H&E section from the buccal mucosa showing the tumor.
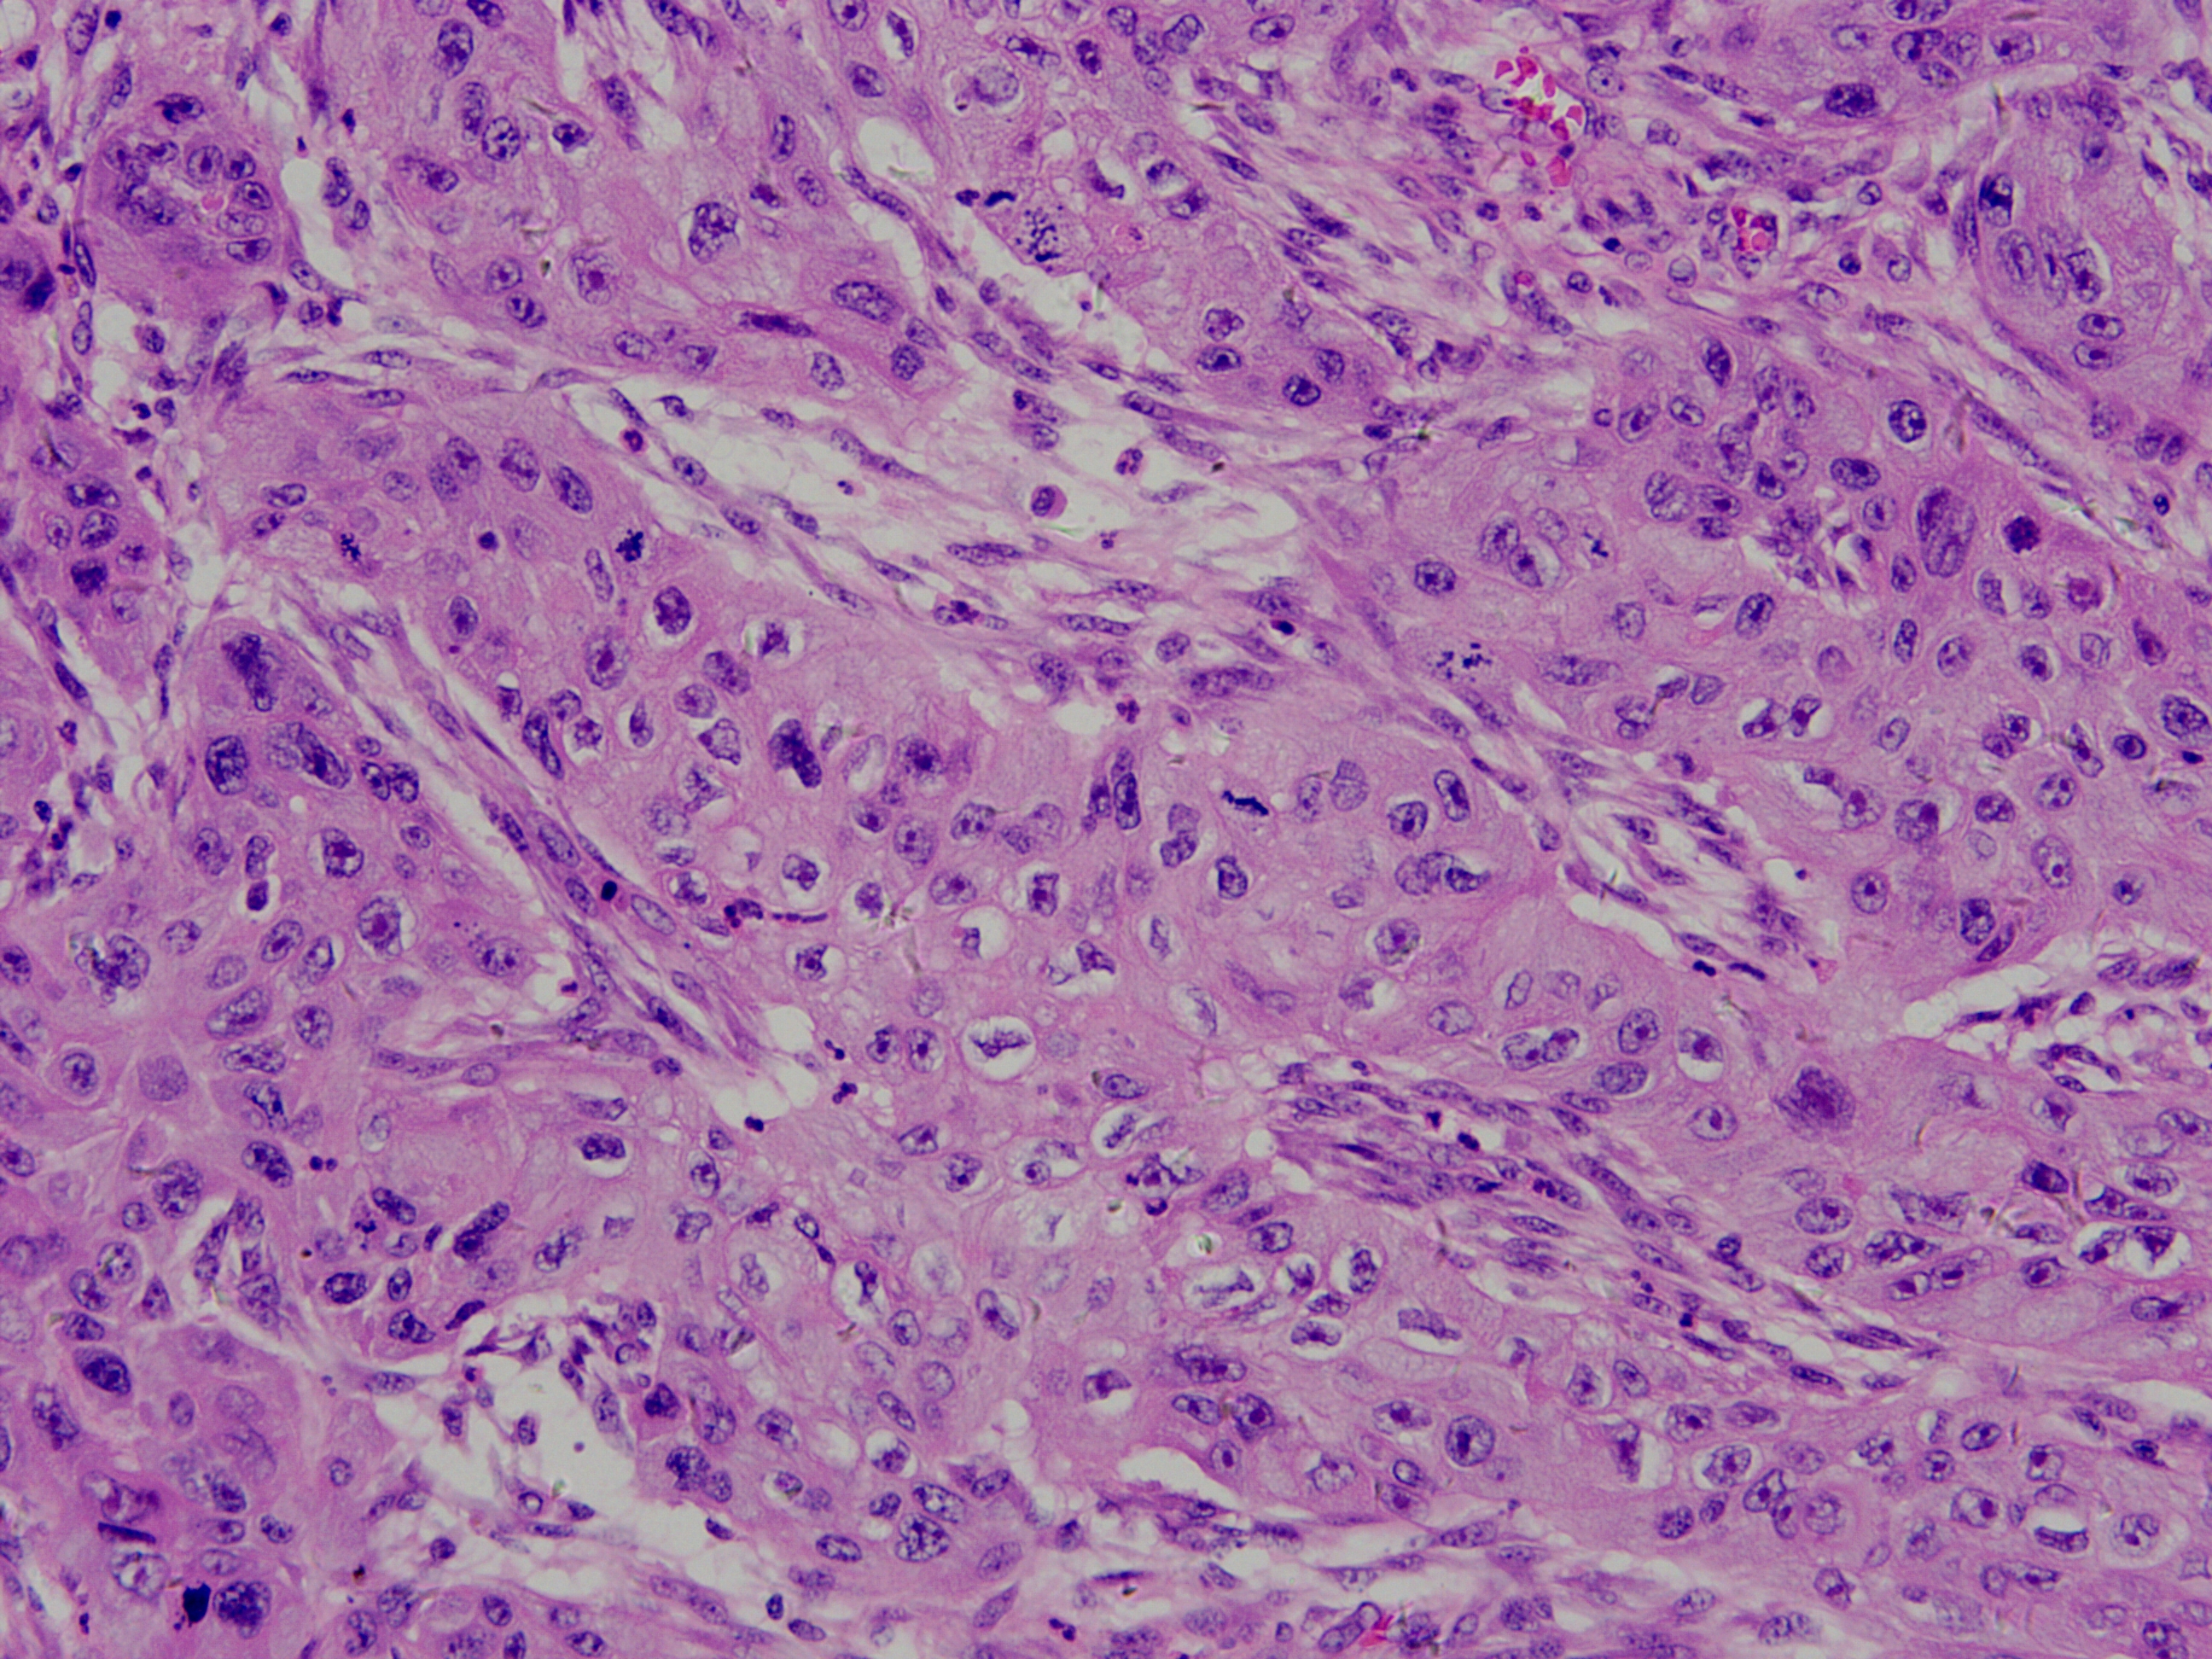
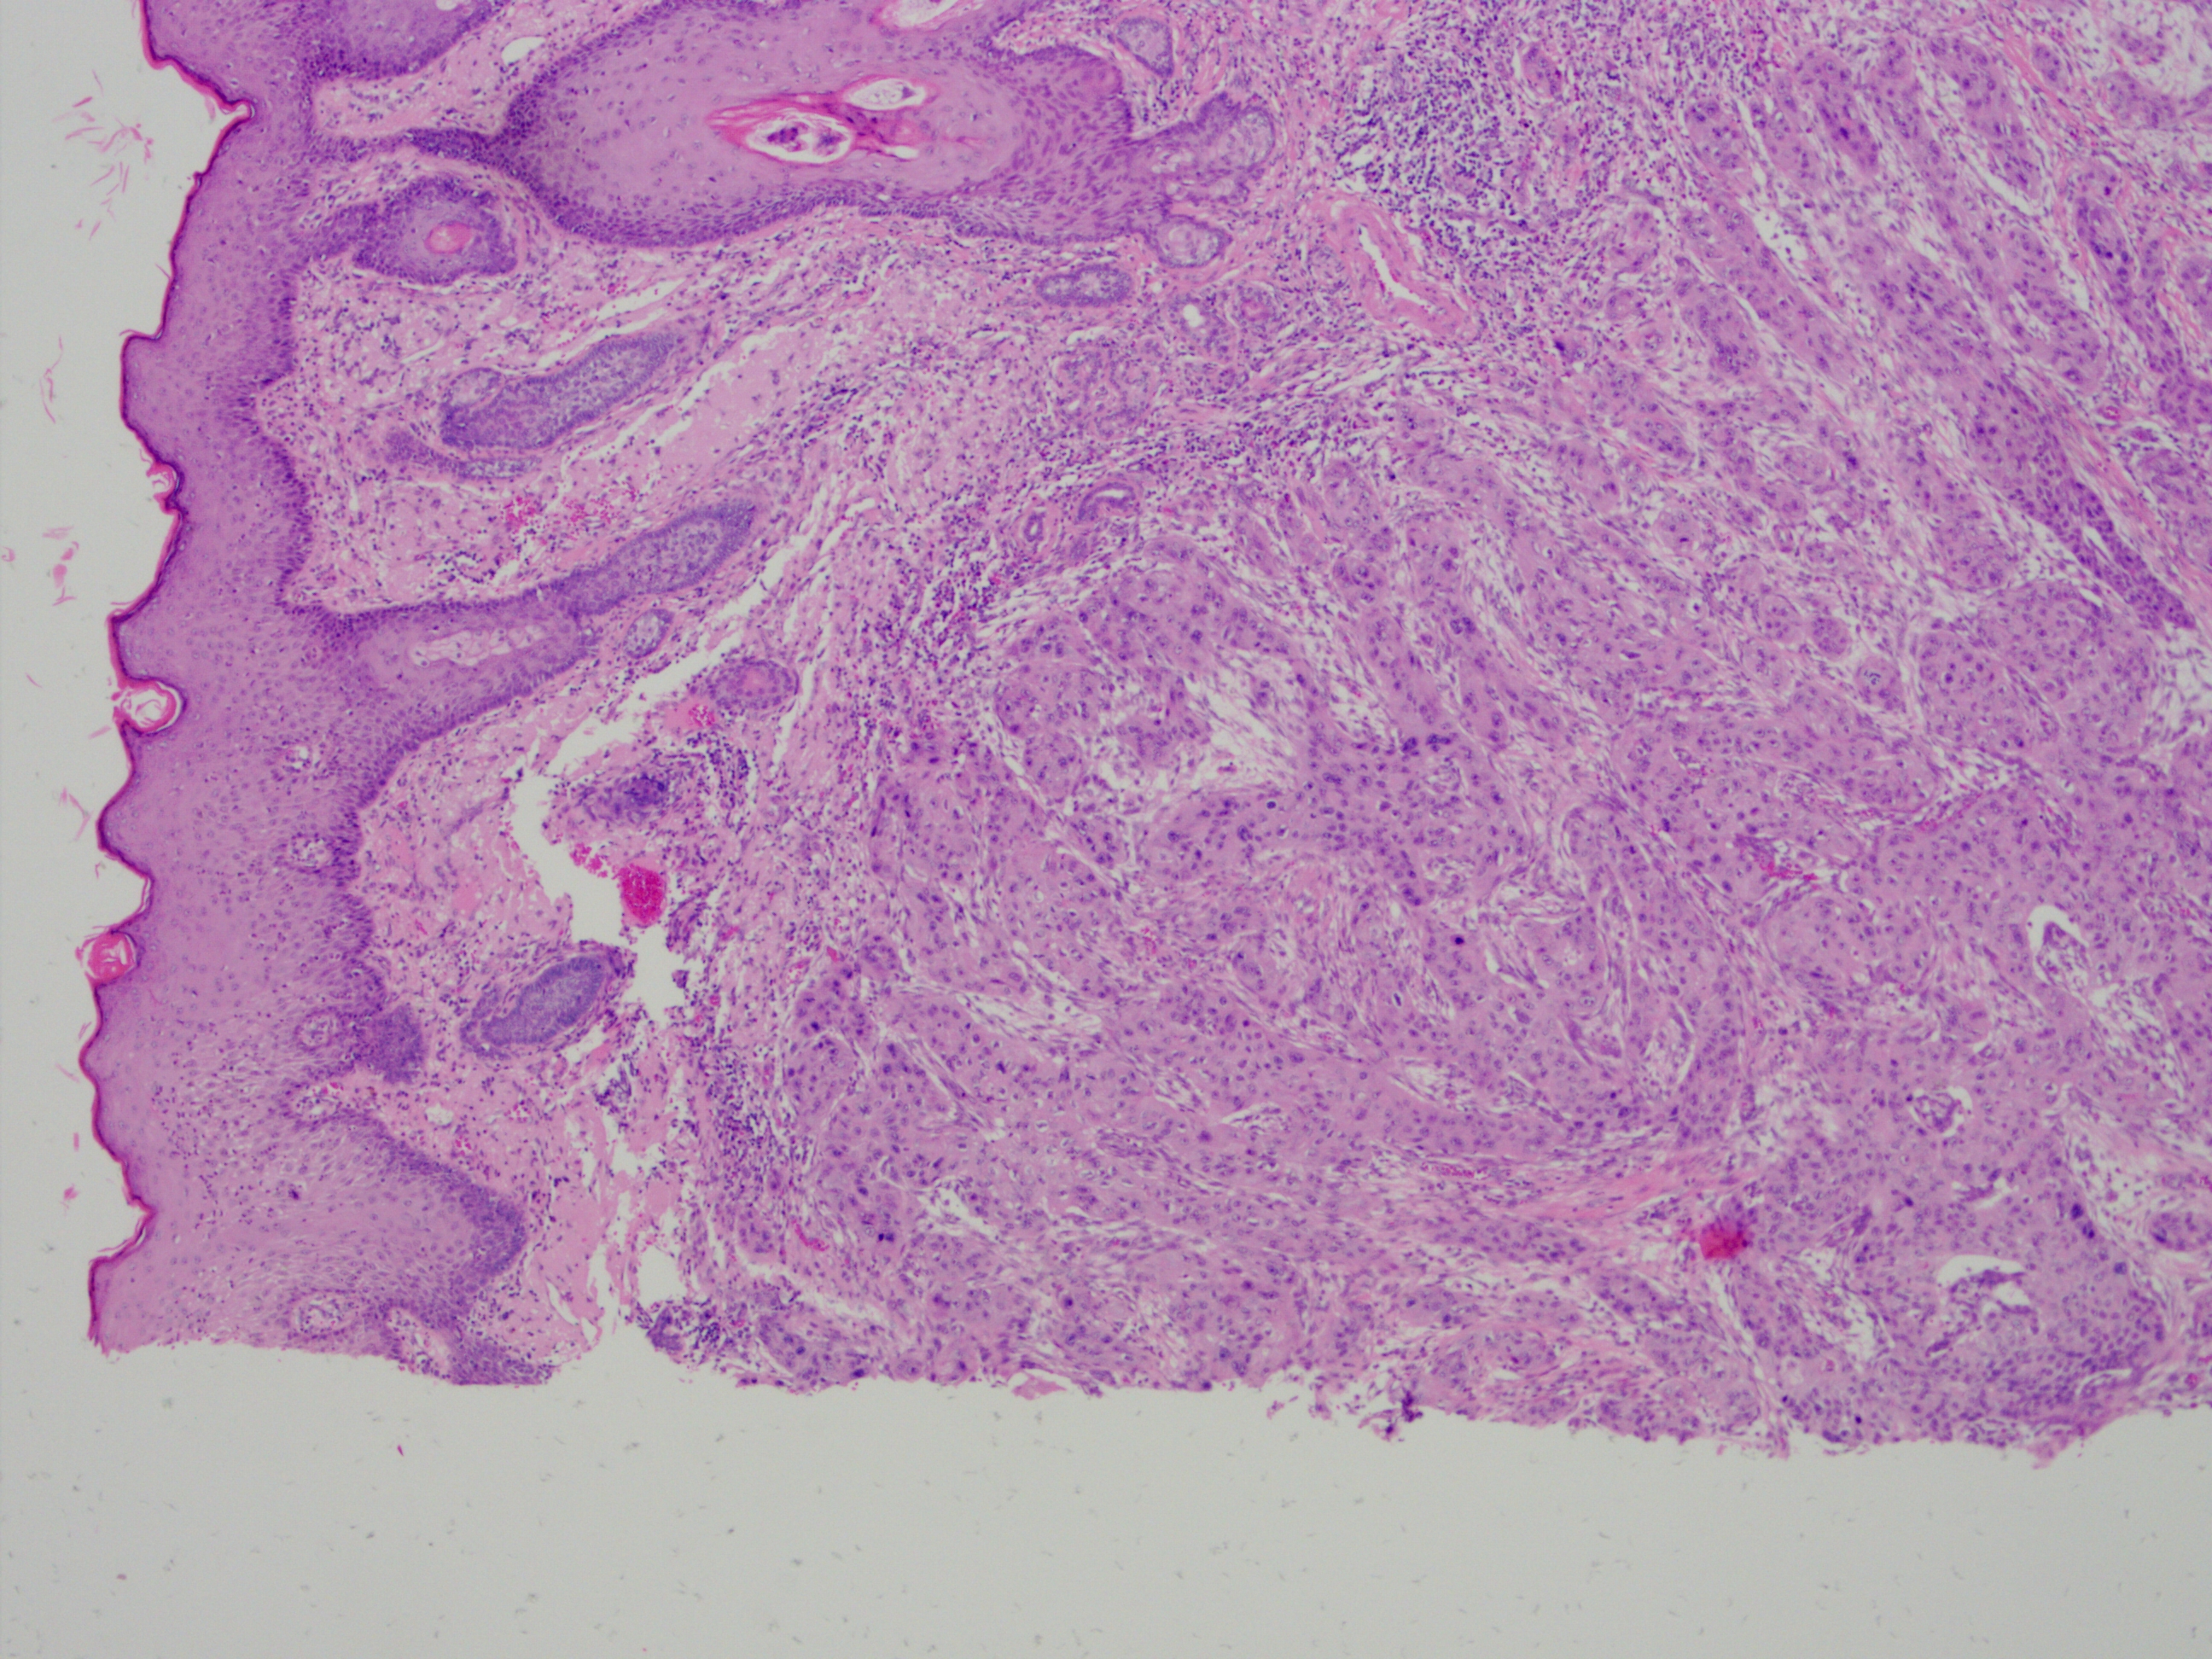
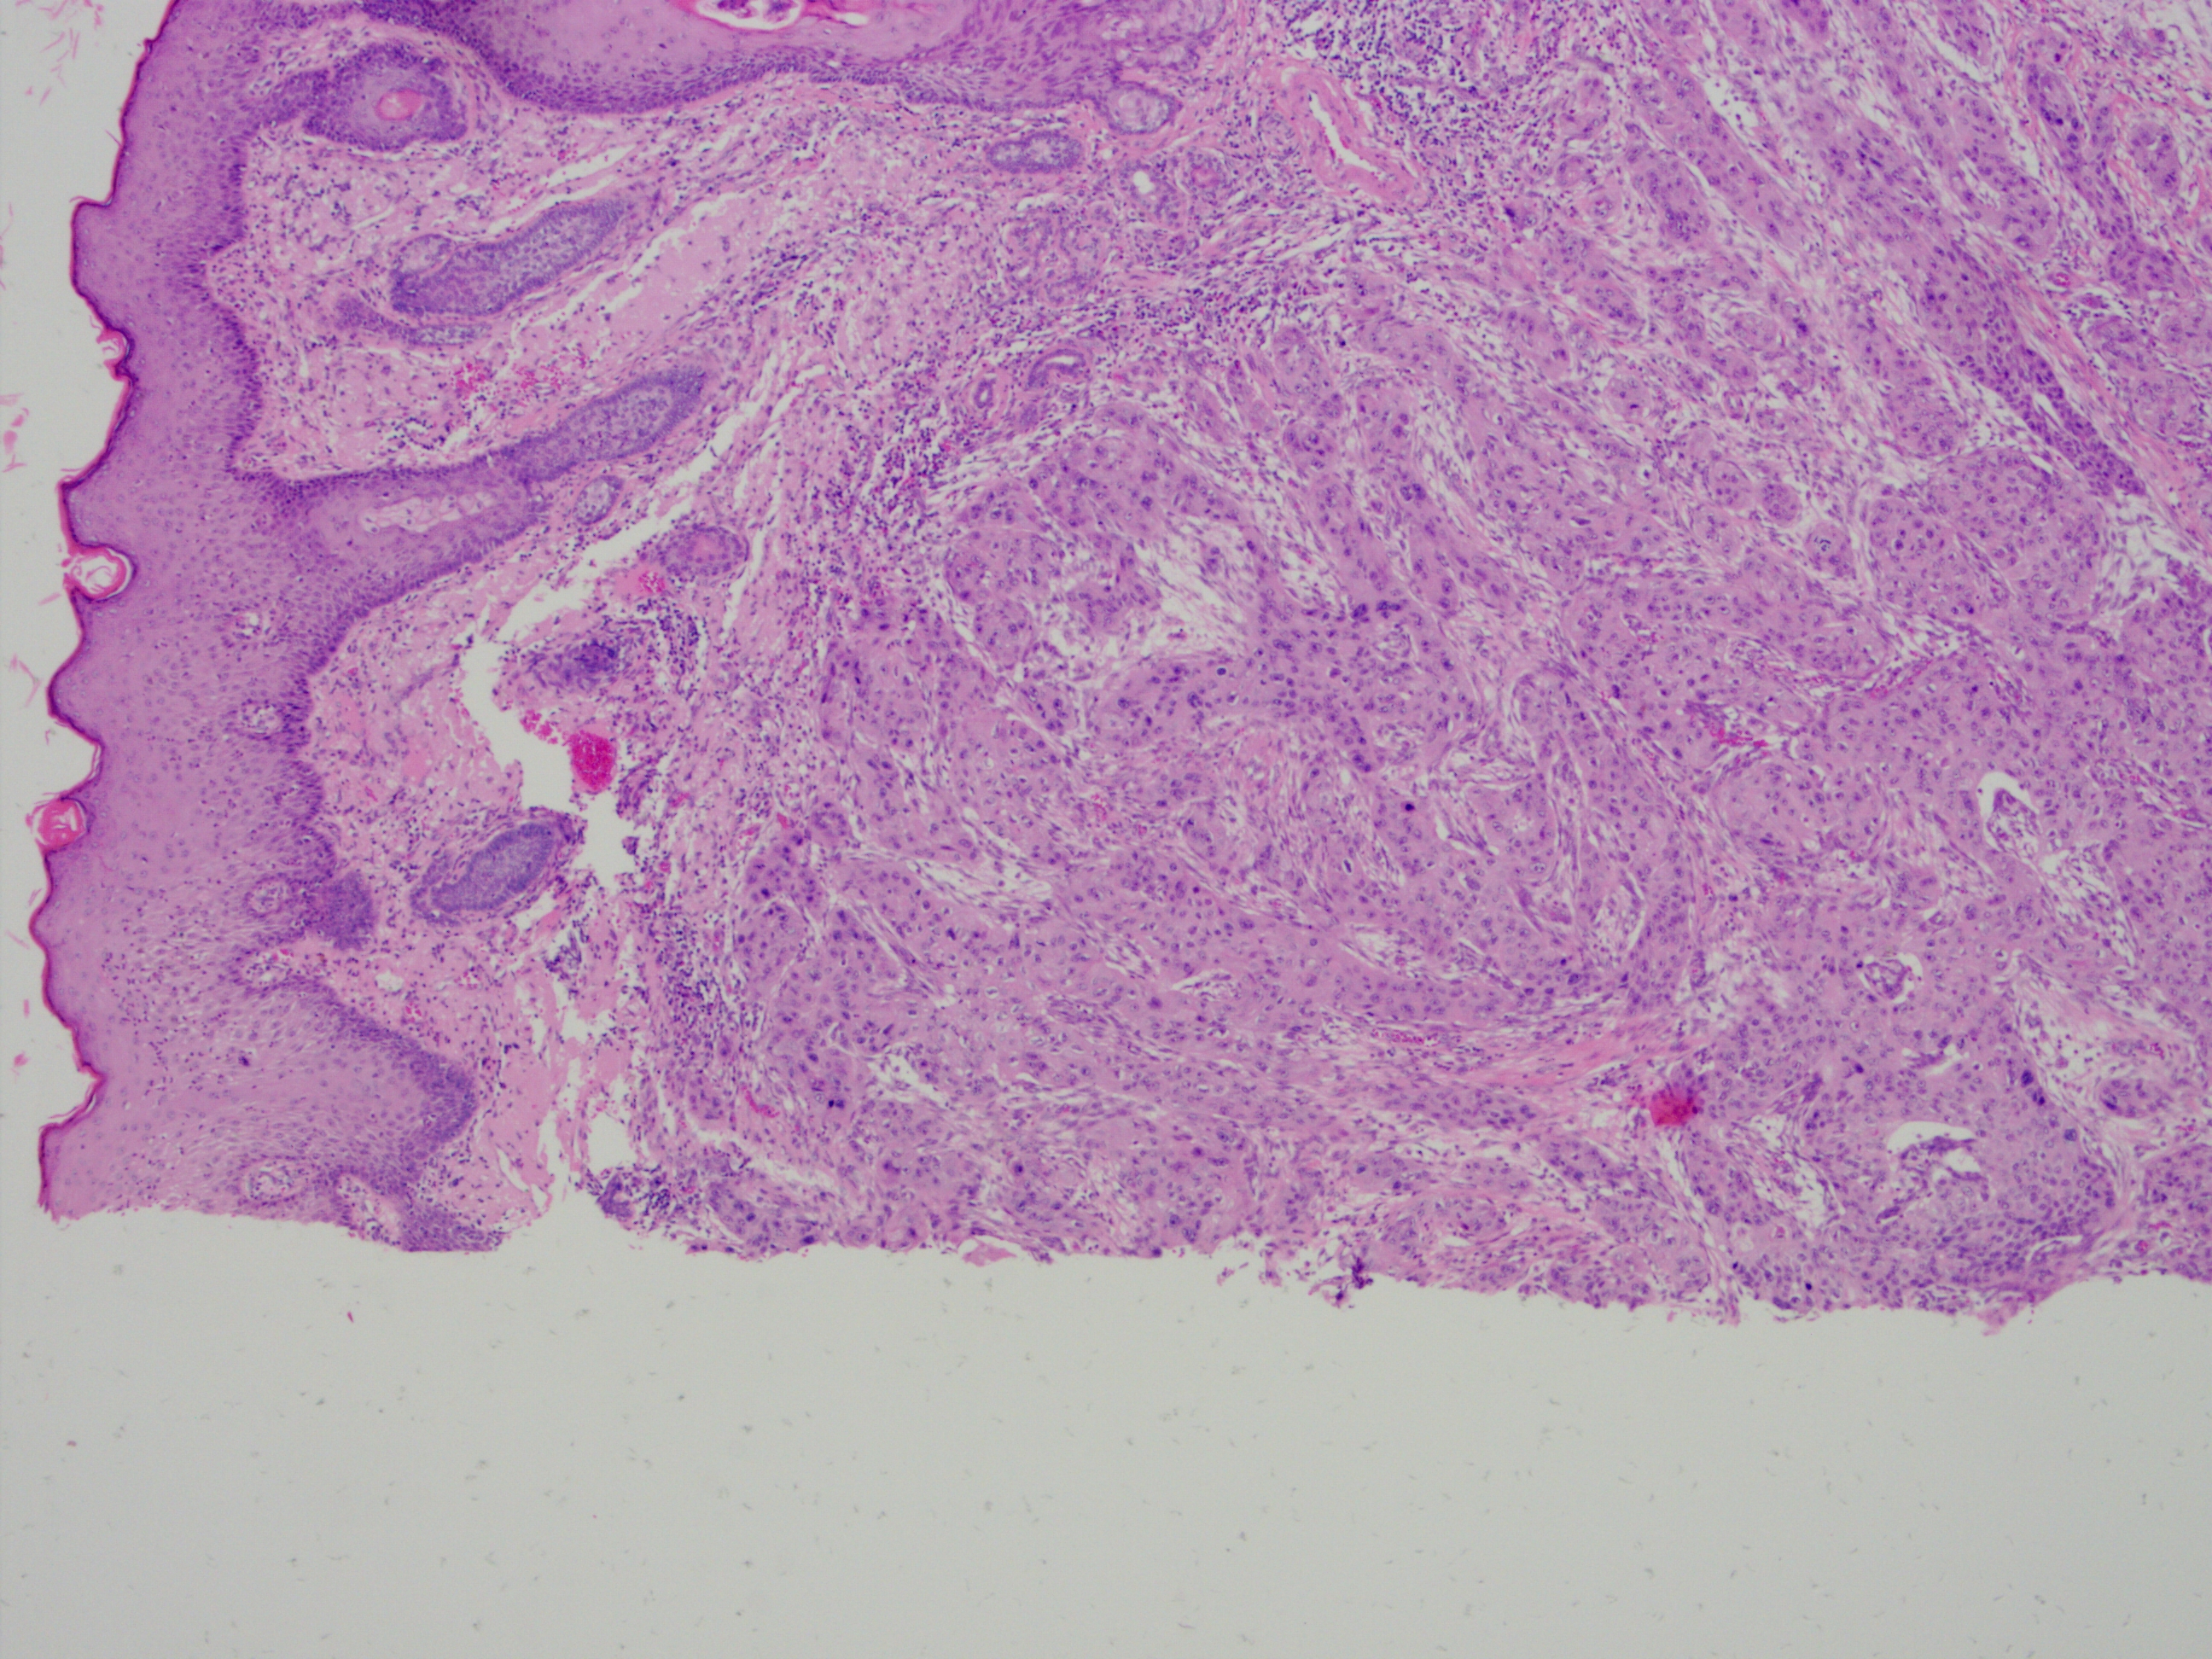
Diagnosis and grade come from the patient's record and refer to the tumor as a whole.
The recorded diagnosis is squamous cell carcinoma, moderately differentiated.